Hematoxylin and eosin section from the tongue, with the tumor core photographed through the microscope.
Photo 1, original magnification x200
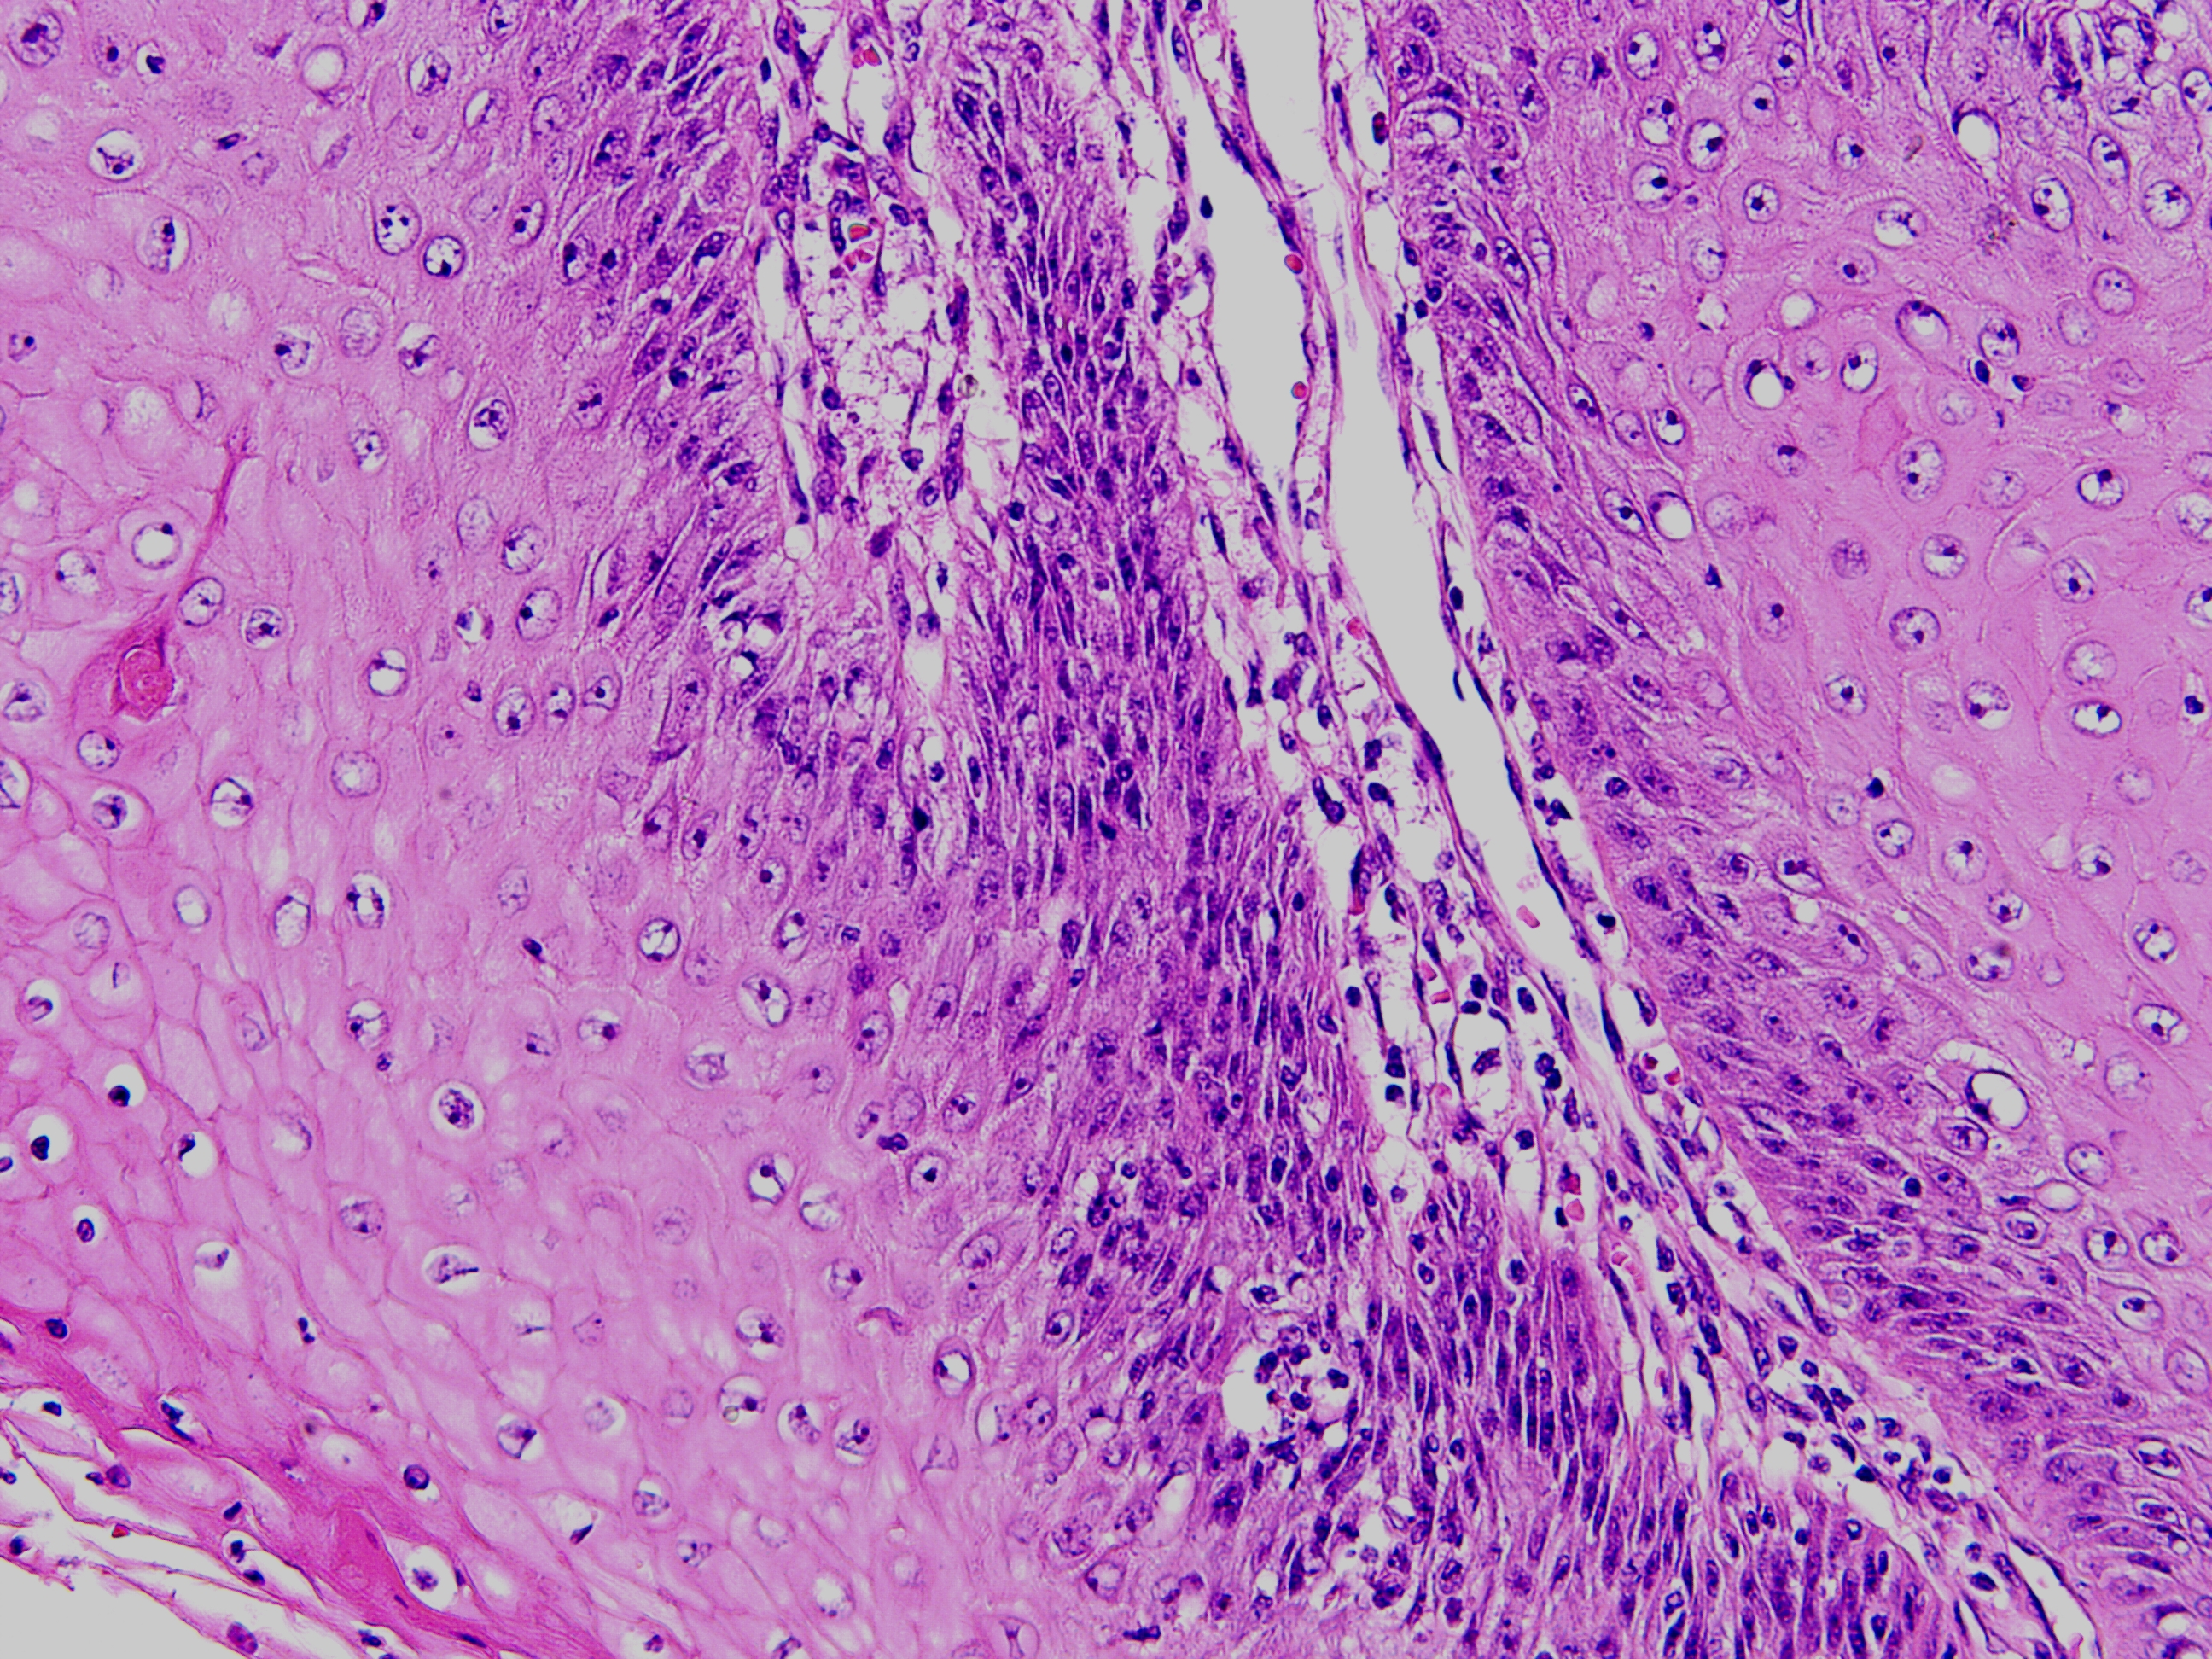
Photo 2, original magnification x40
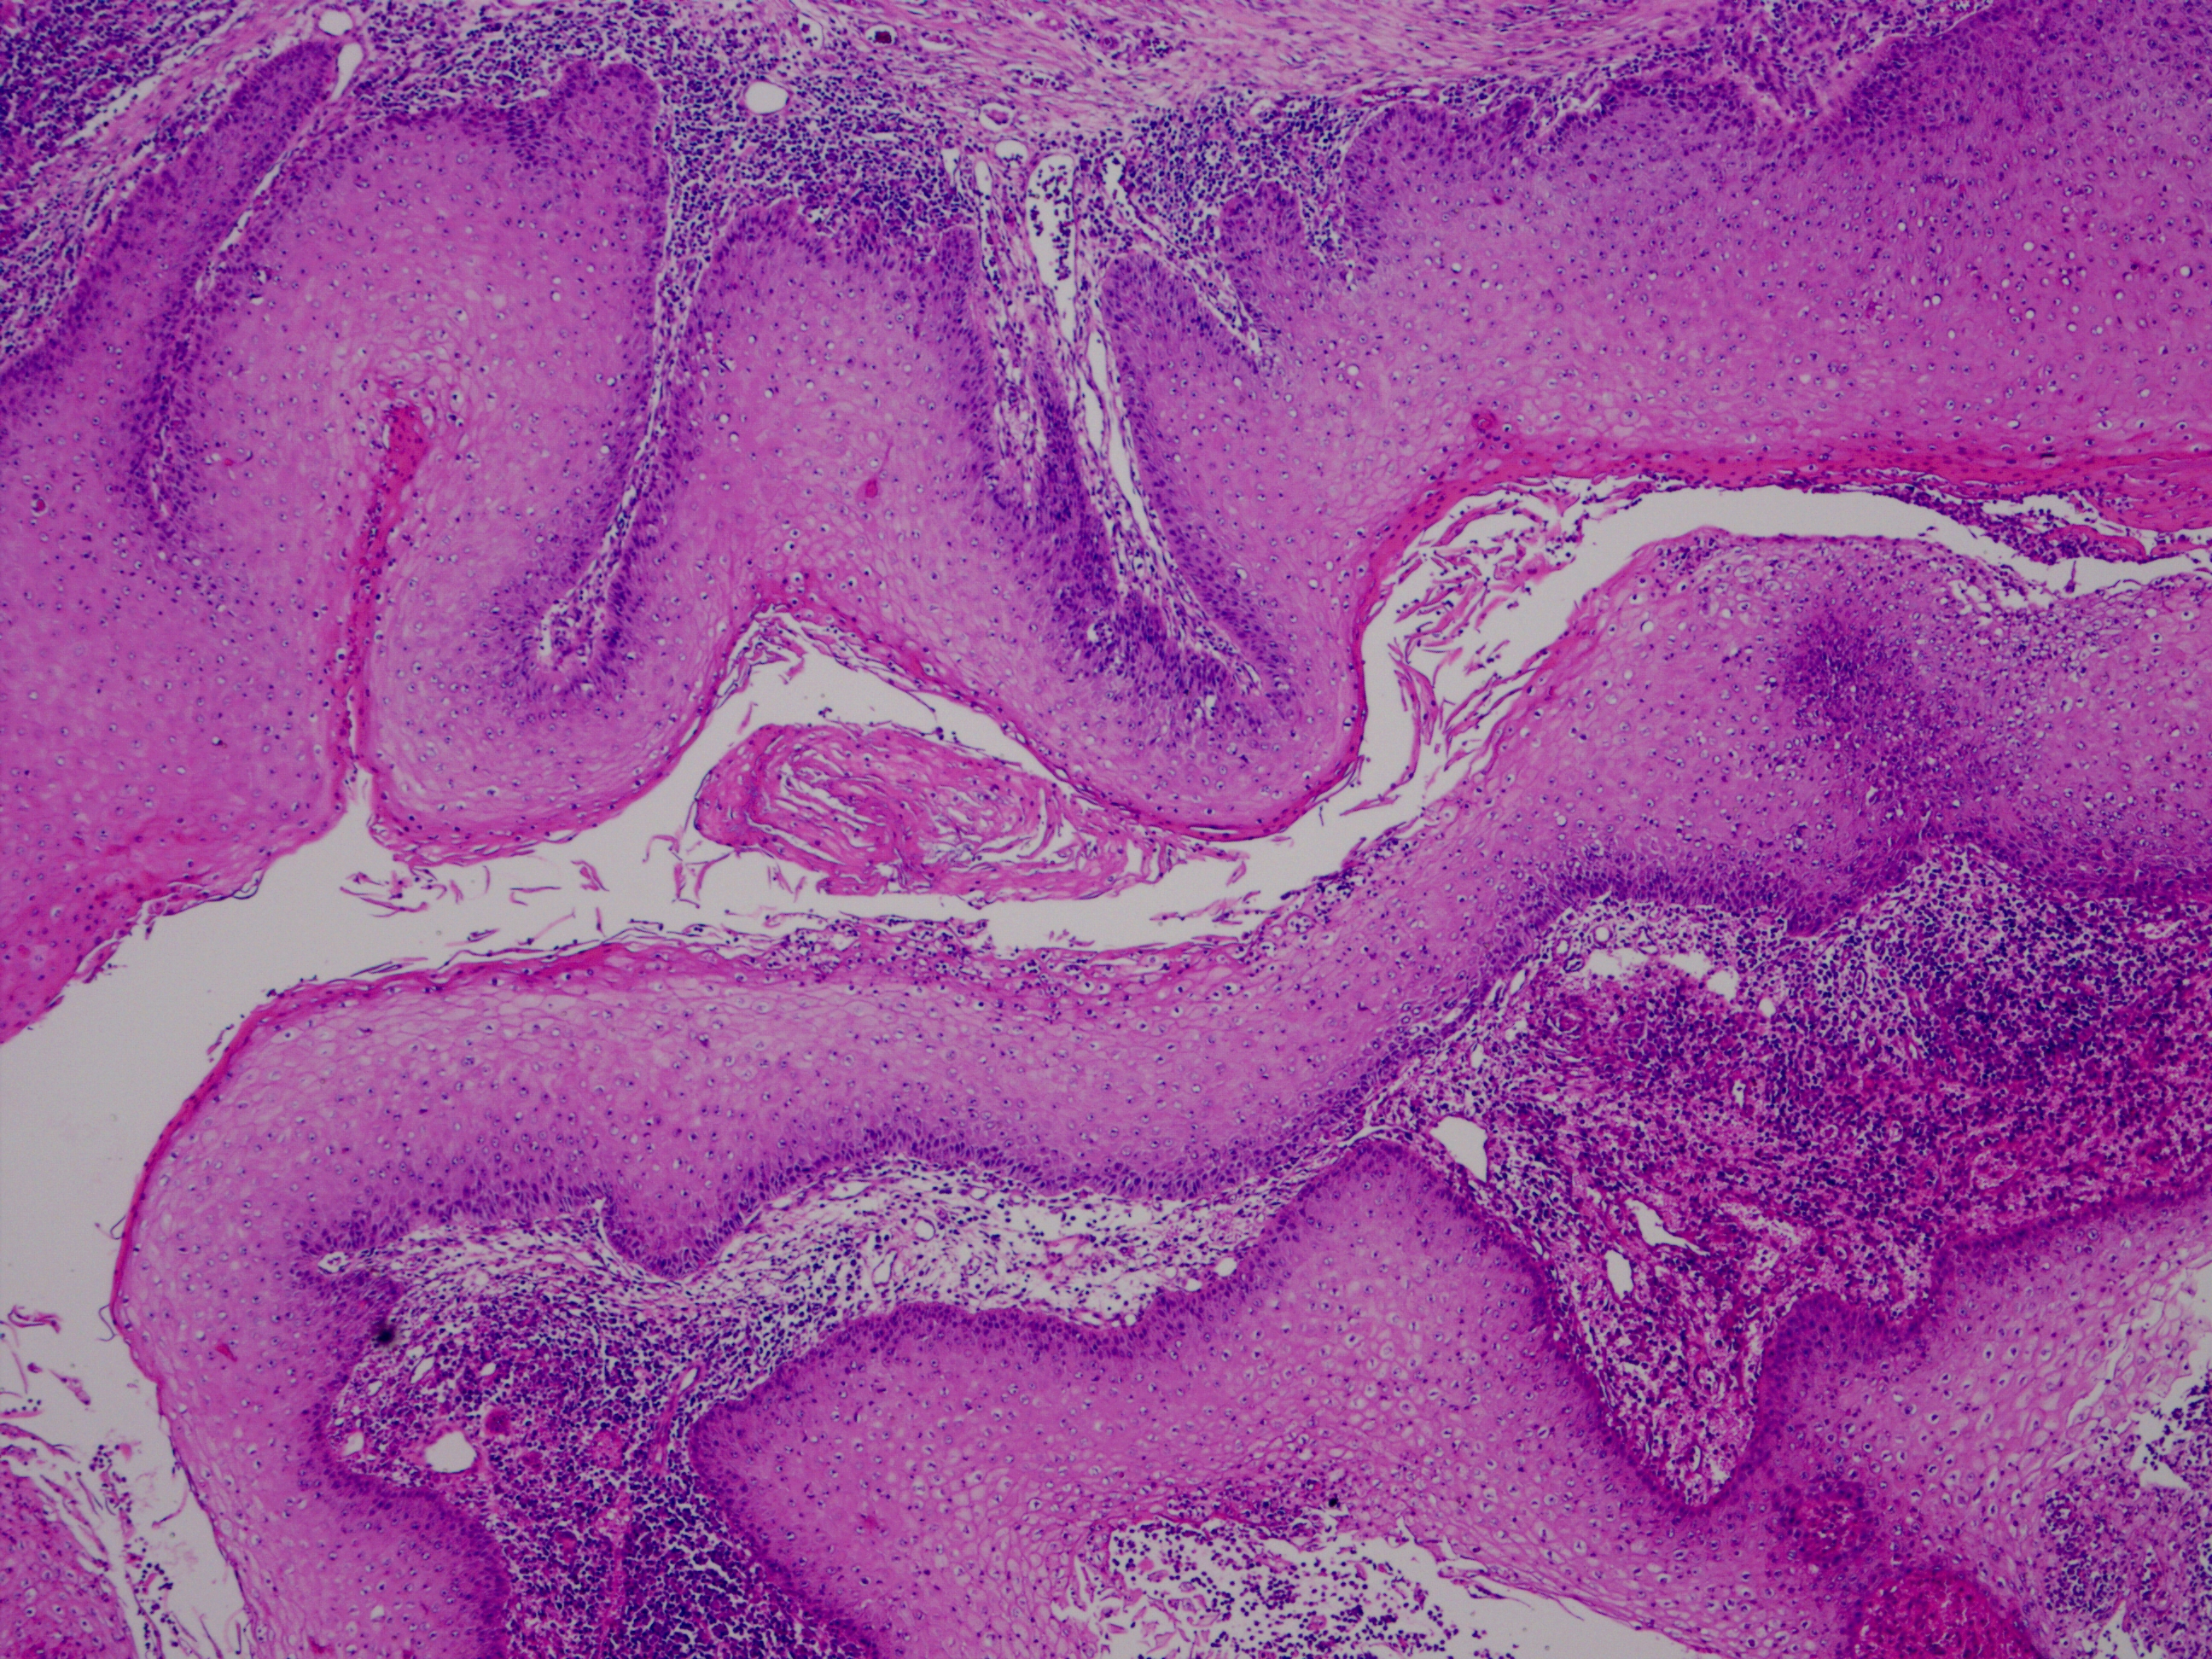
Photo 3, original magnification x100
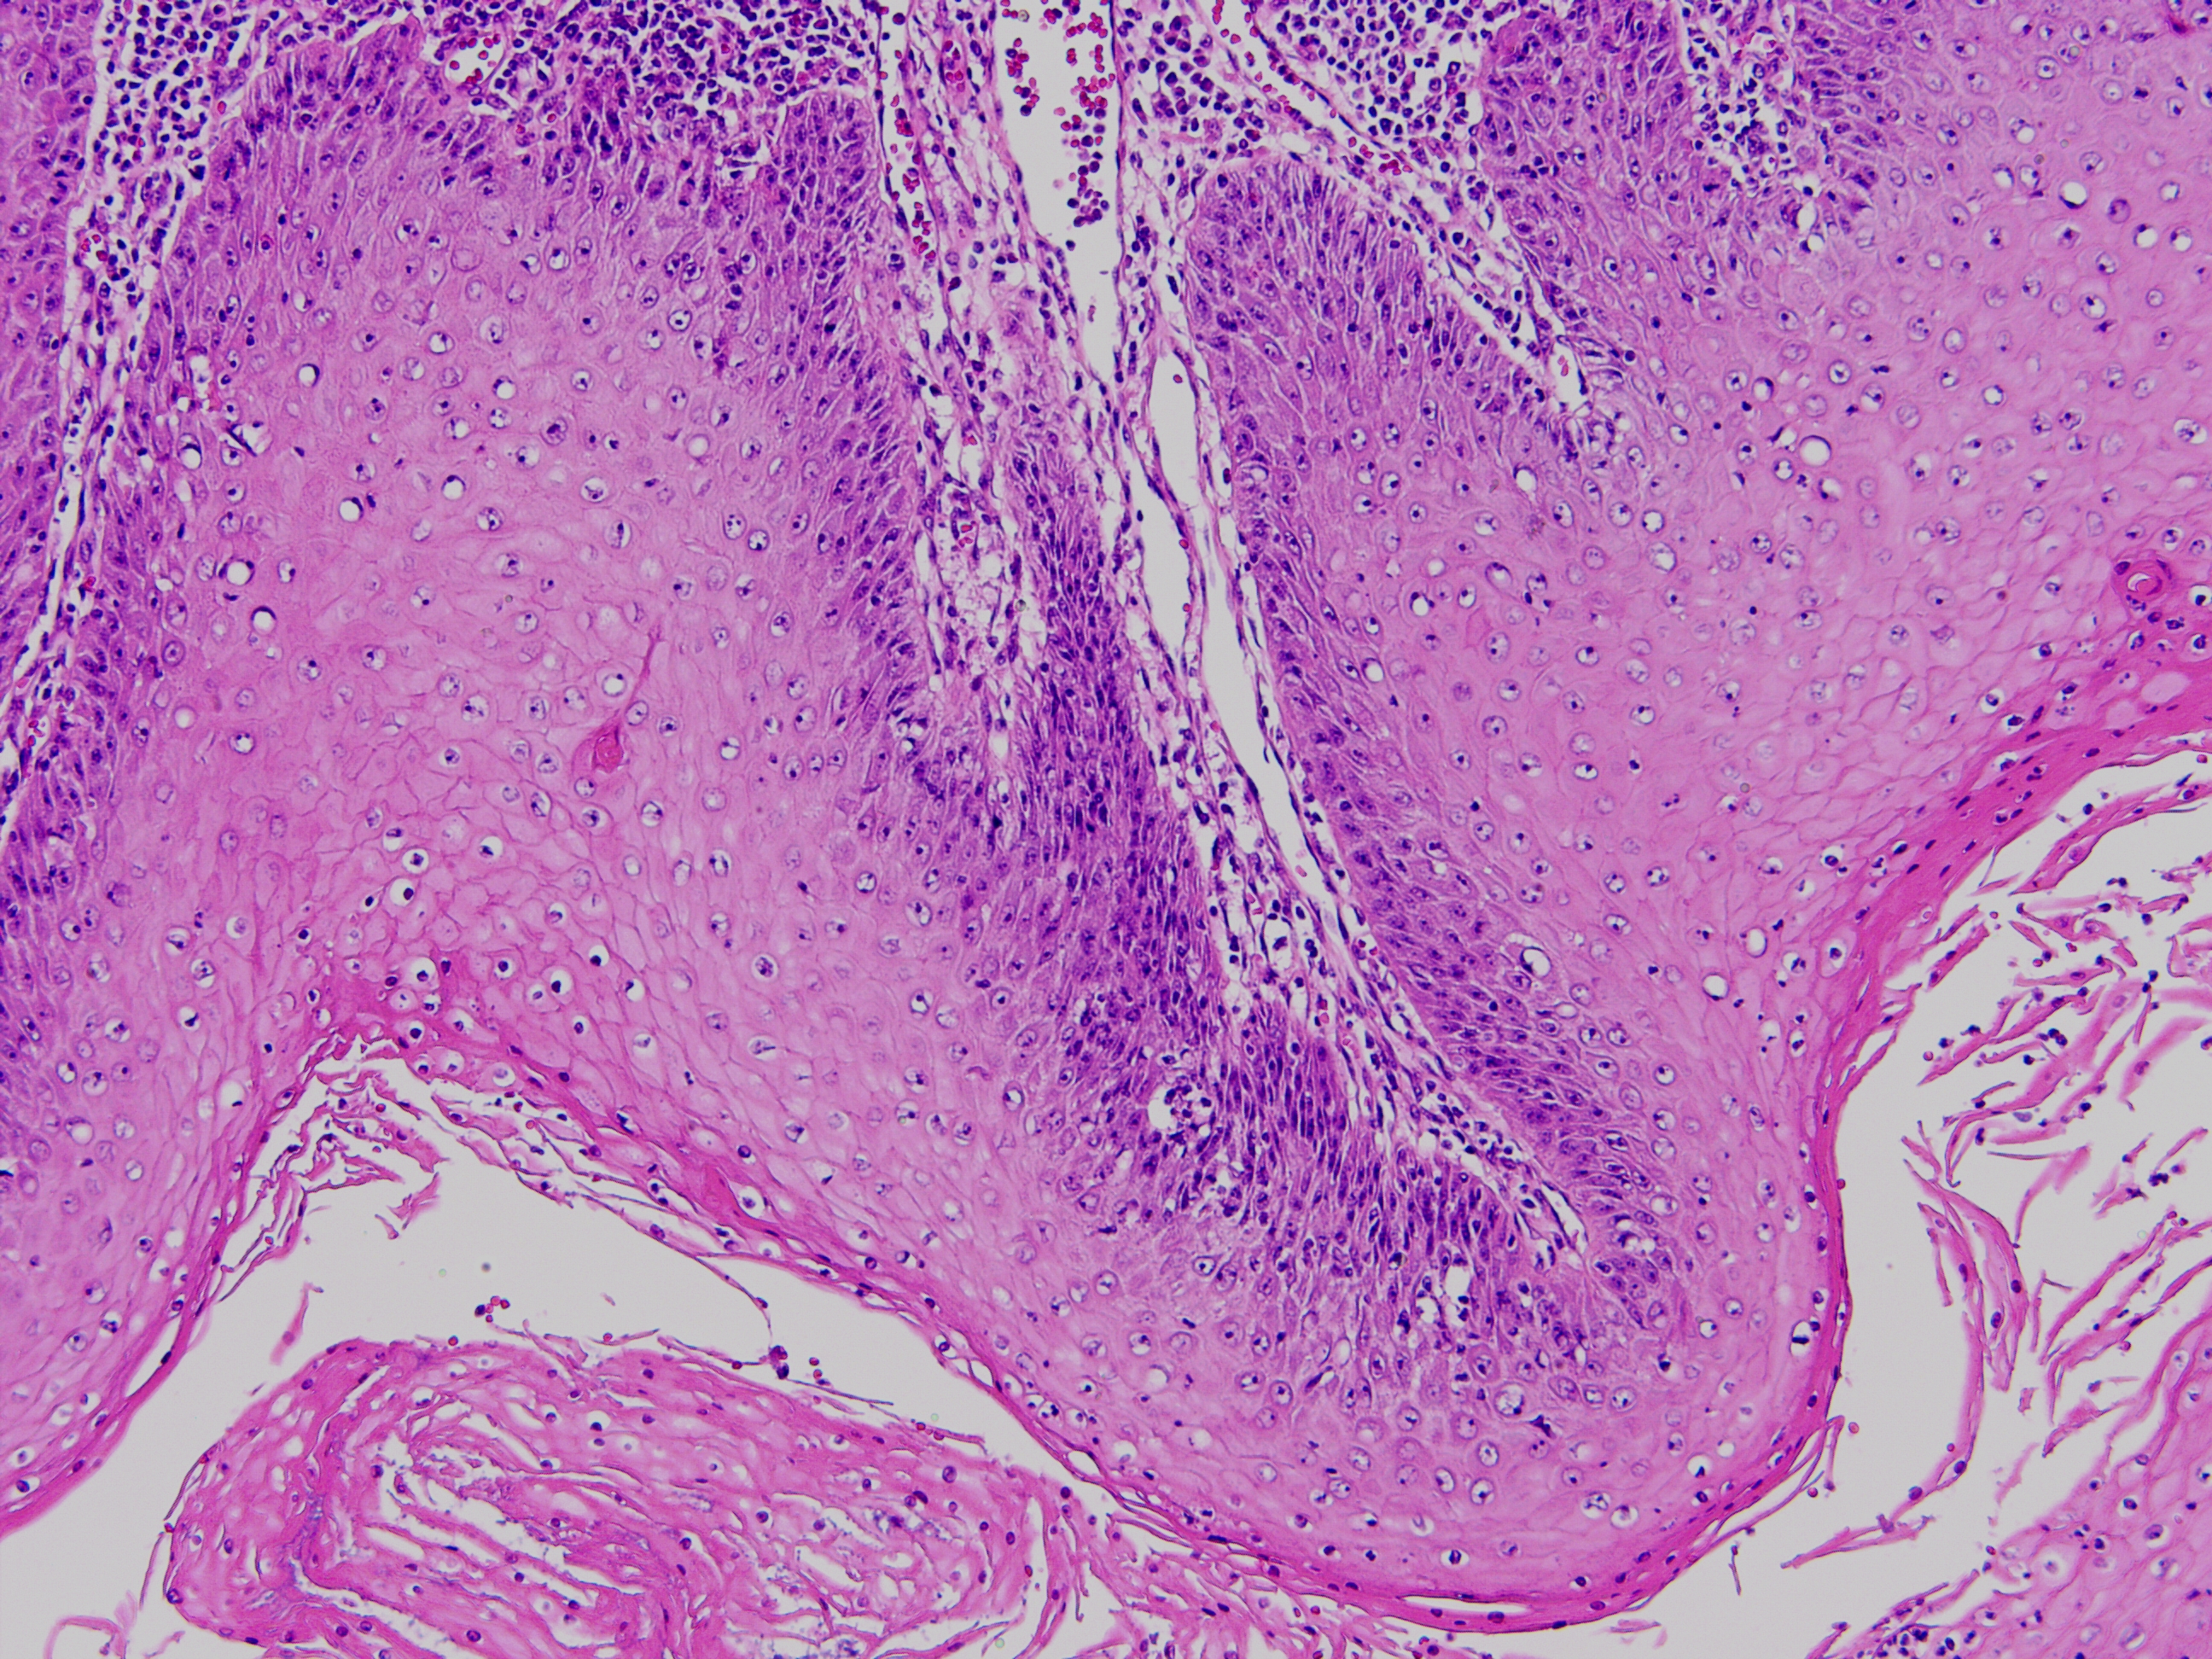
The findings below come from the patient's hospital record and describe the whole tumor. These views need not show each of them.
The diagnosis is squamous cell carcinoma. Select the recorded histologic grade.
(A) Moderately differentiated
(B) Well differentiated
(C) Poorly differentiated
Answer: (B) Well differentiated.
The record shows no perineural invasion (PNI), vascular invasion or lymph node metastasis. The record gives the resection margin as negative.